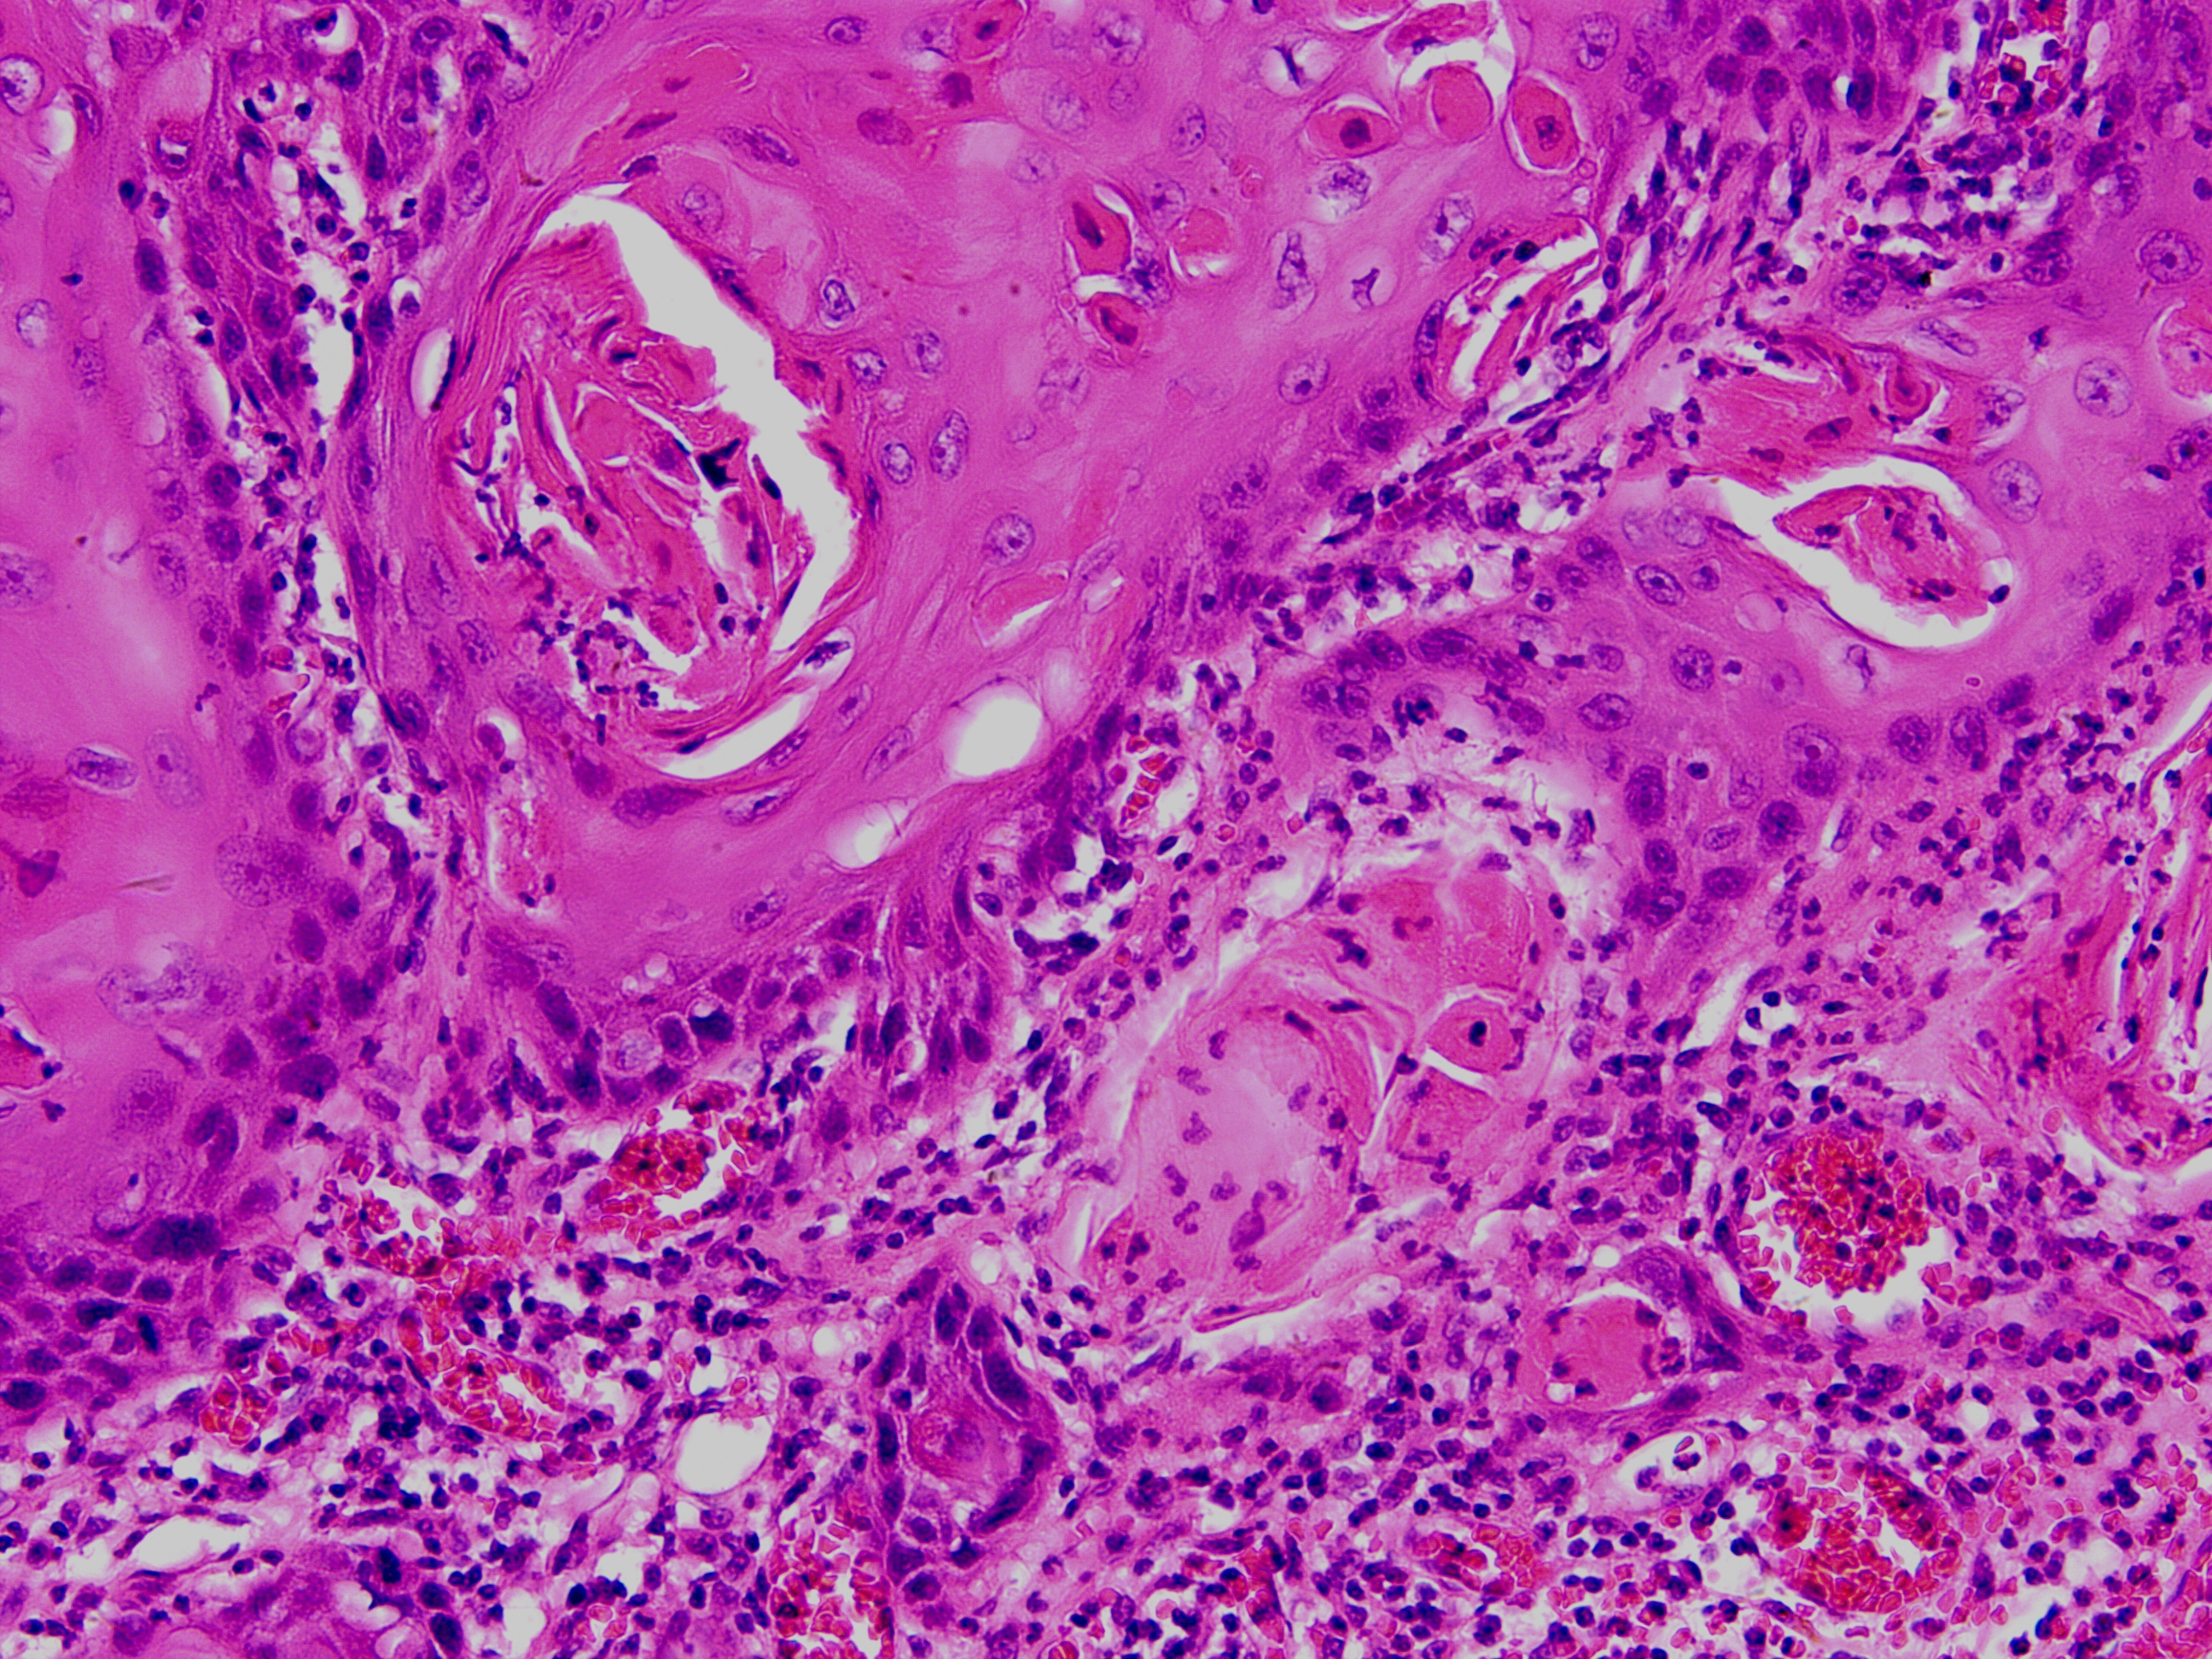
Image 1: H&E stain, ×200.
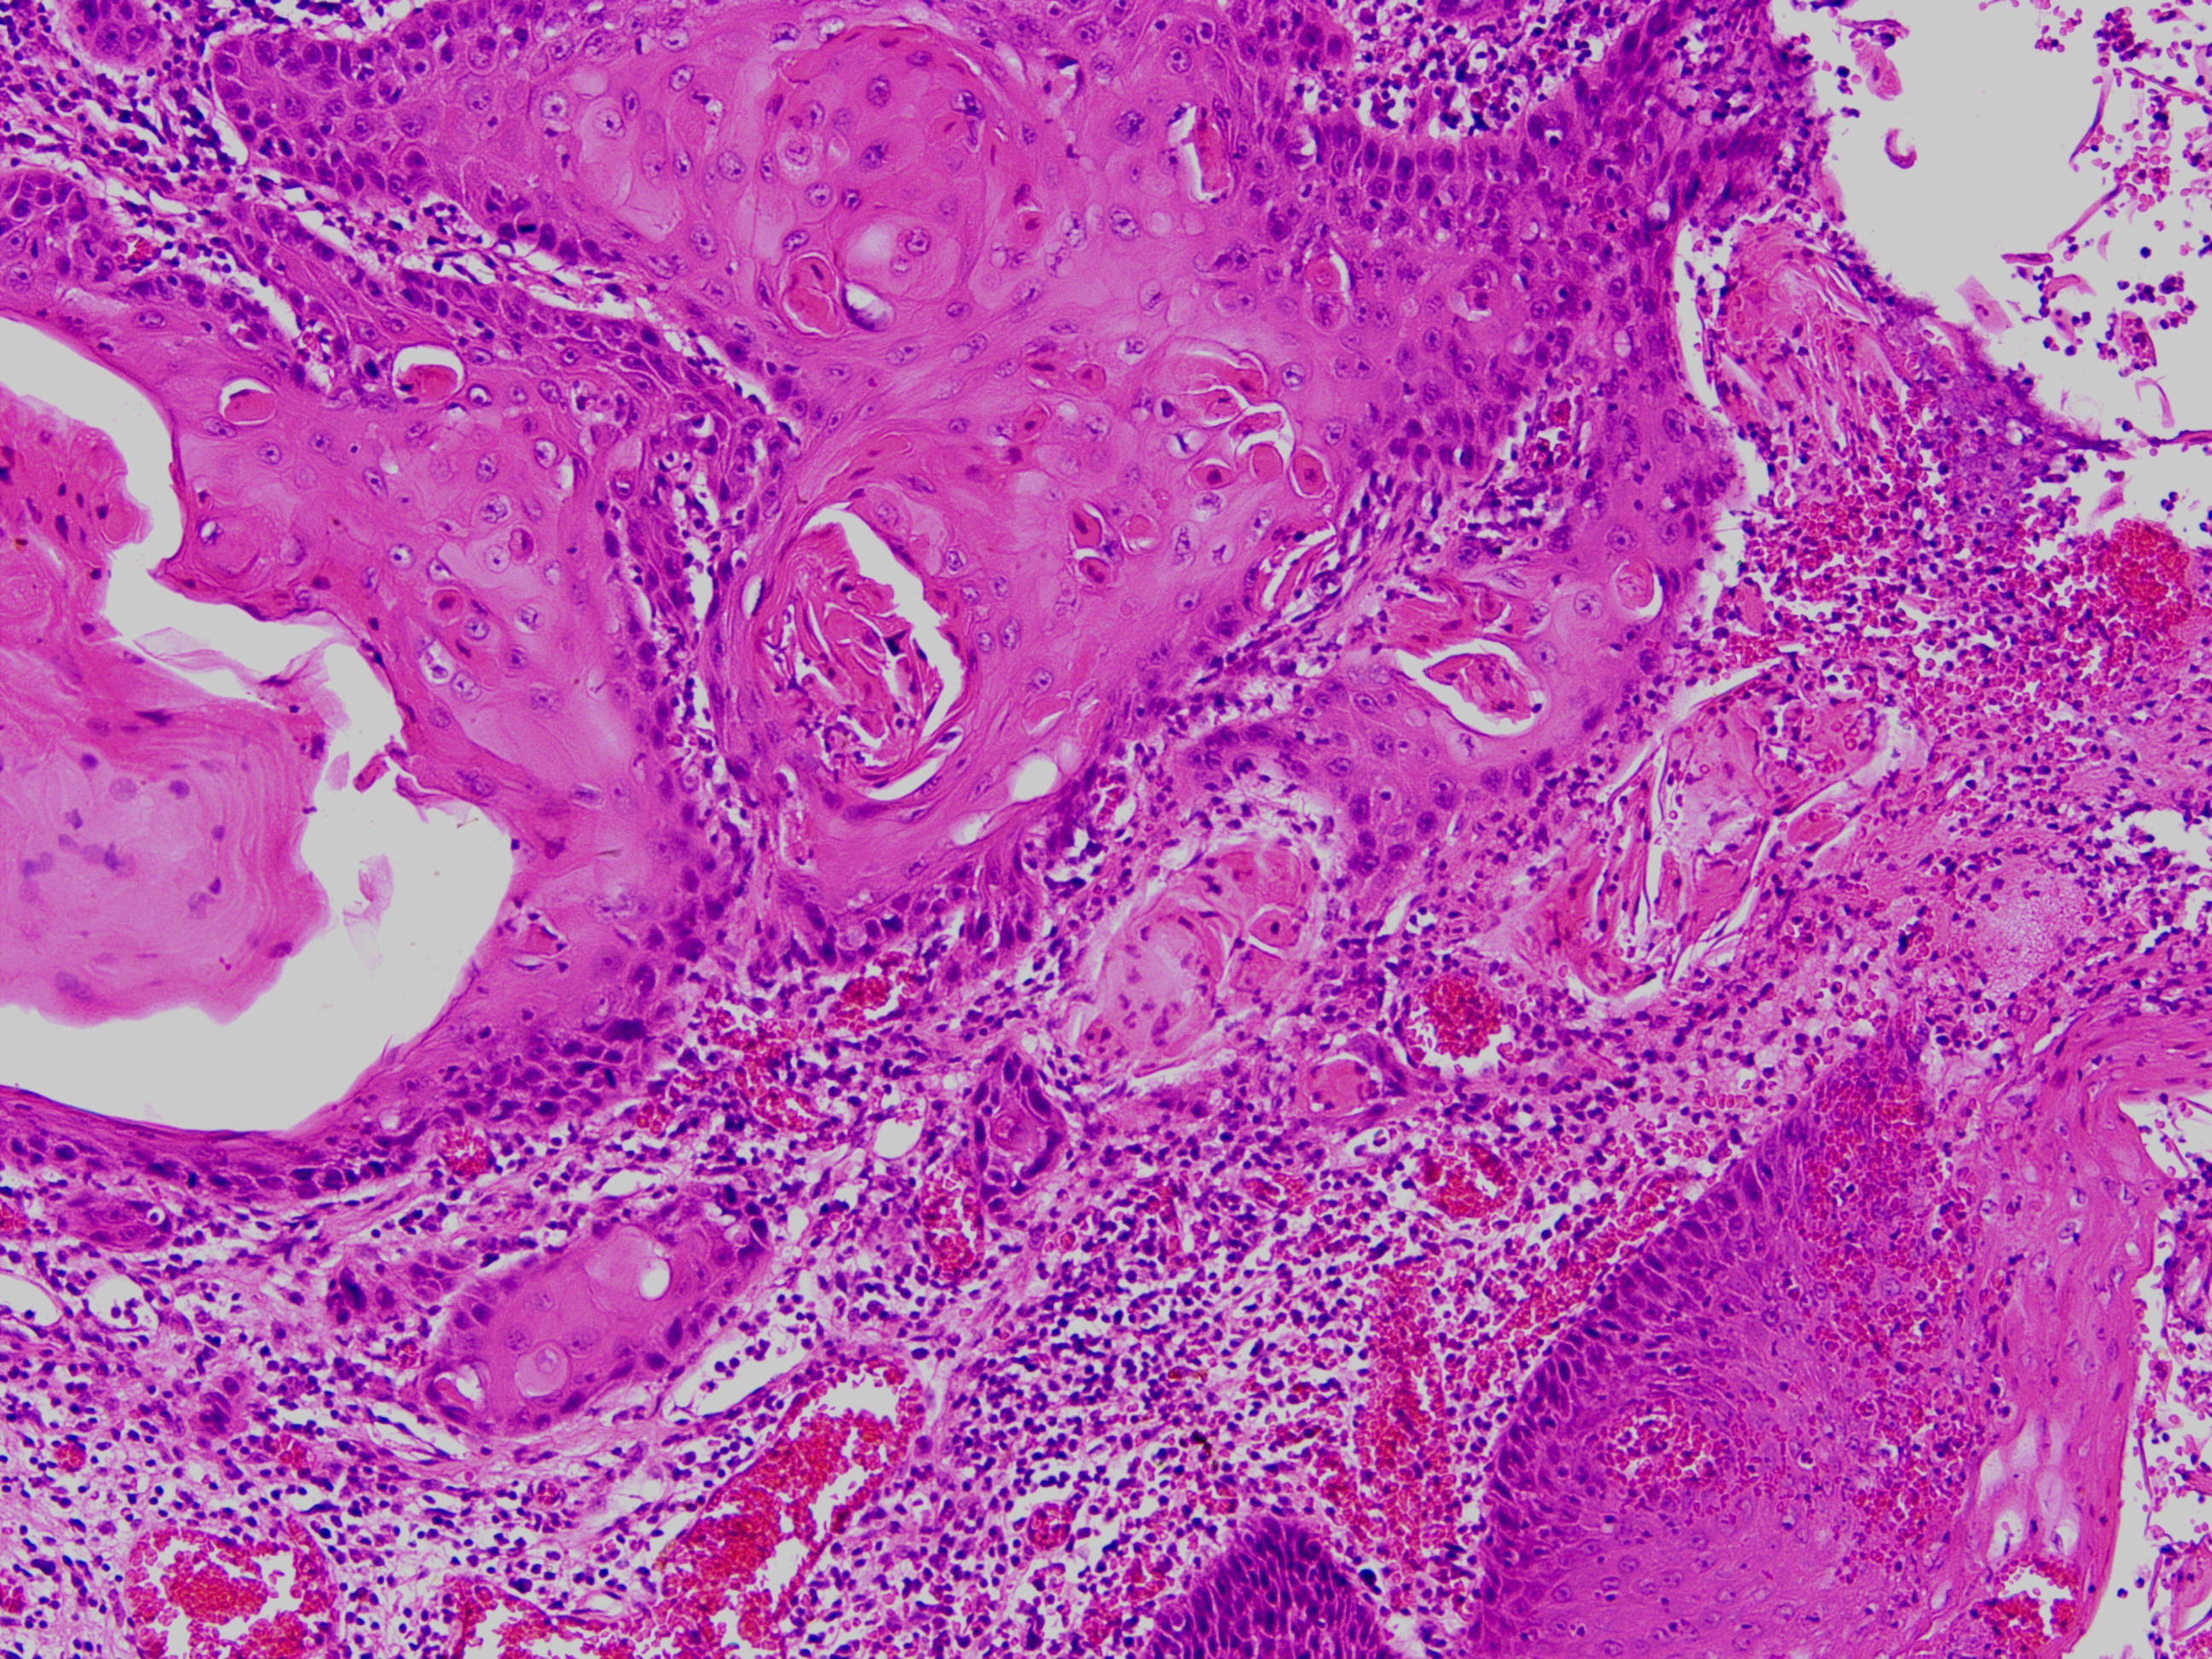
Image 2: H&E stain, ×100.
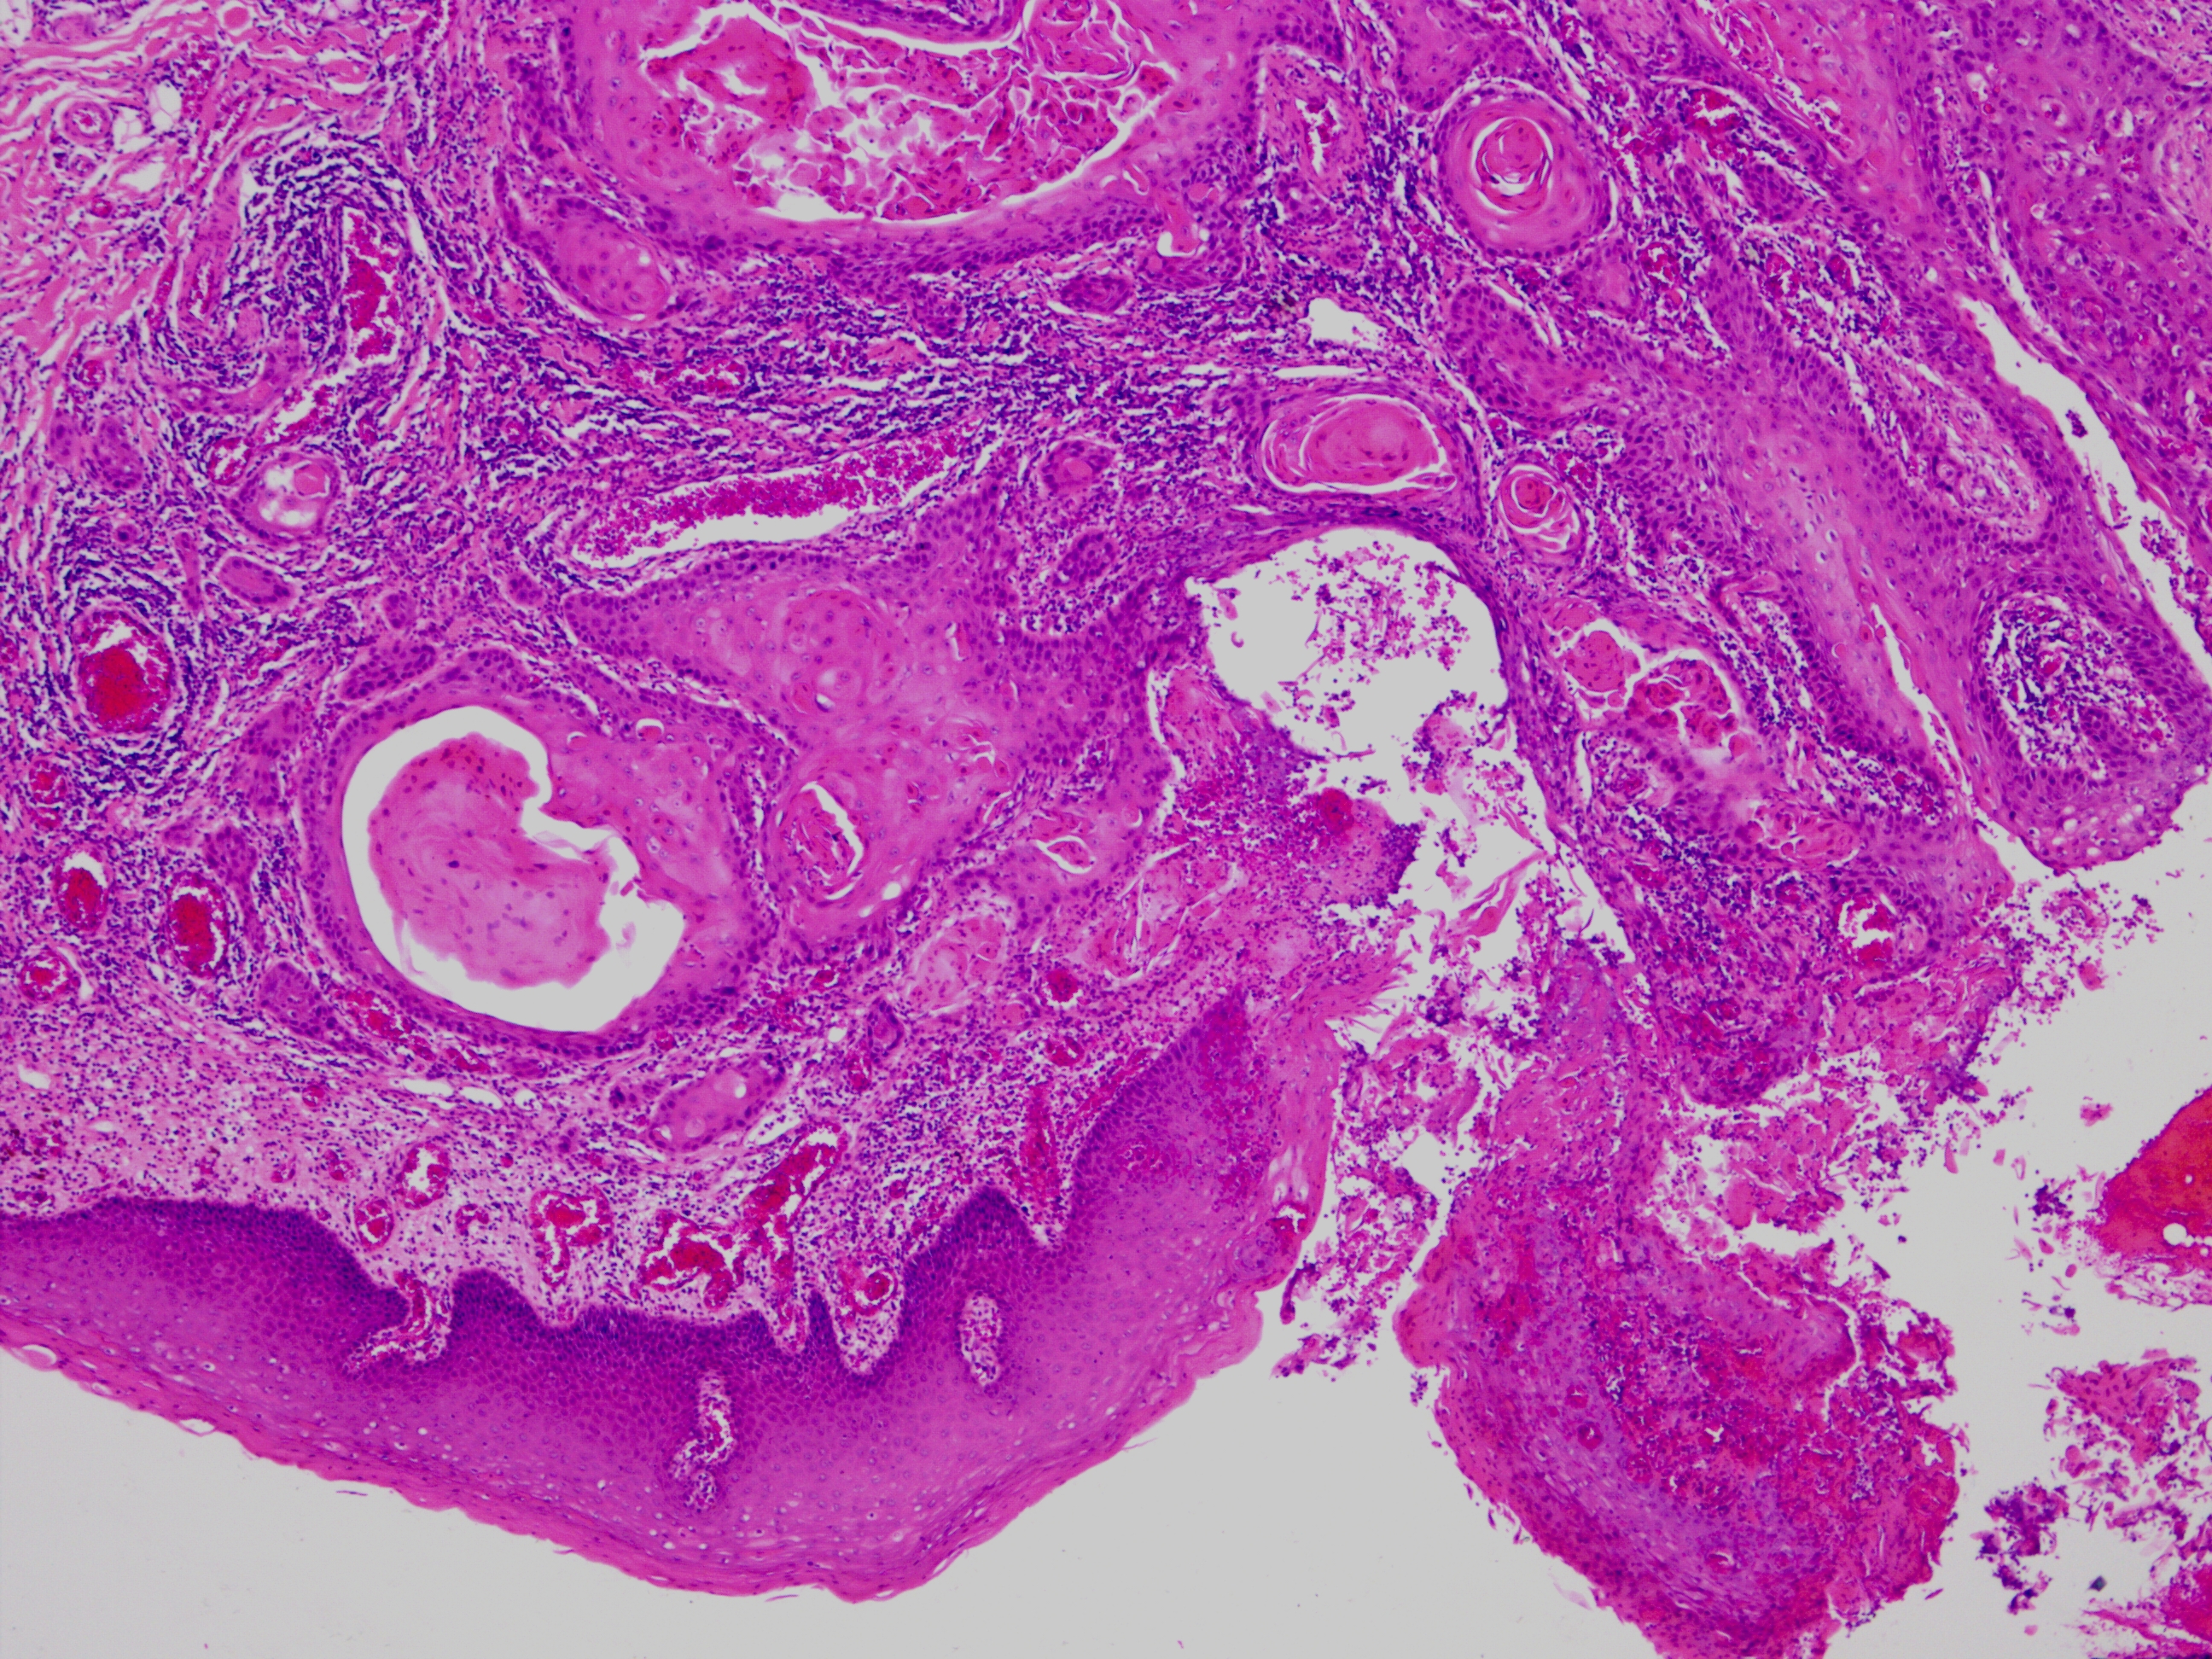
Image 3: H&E stain, ×40.
Histology of a lesion of the inner cheek (H&E). The pathologist photographed the tumor.
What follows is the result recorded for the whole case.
The tumor was diagnosed as squamous cell carcinoma (SCC), well differentiated.